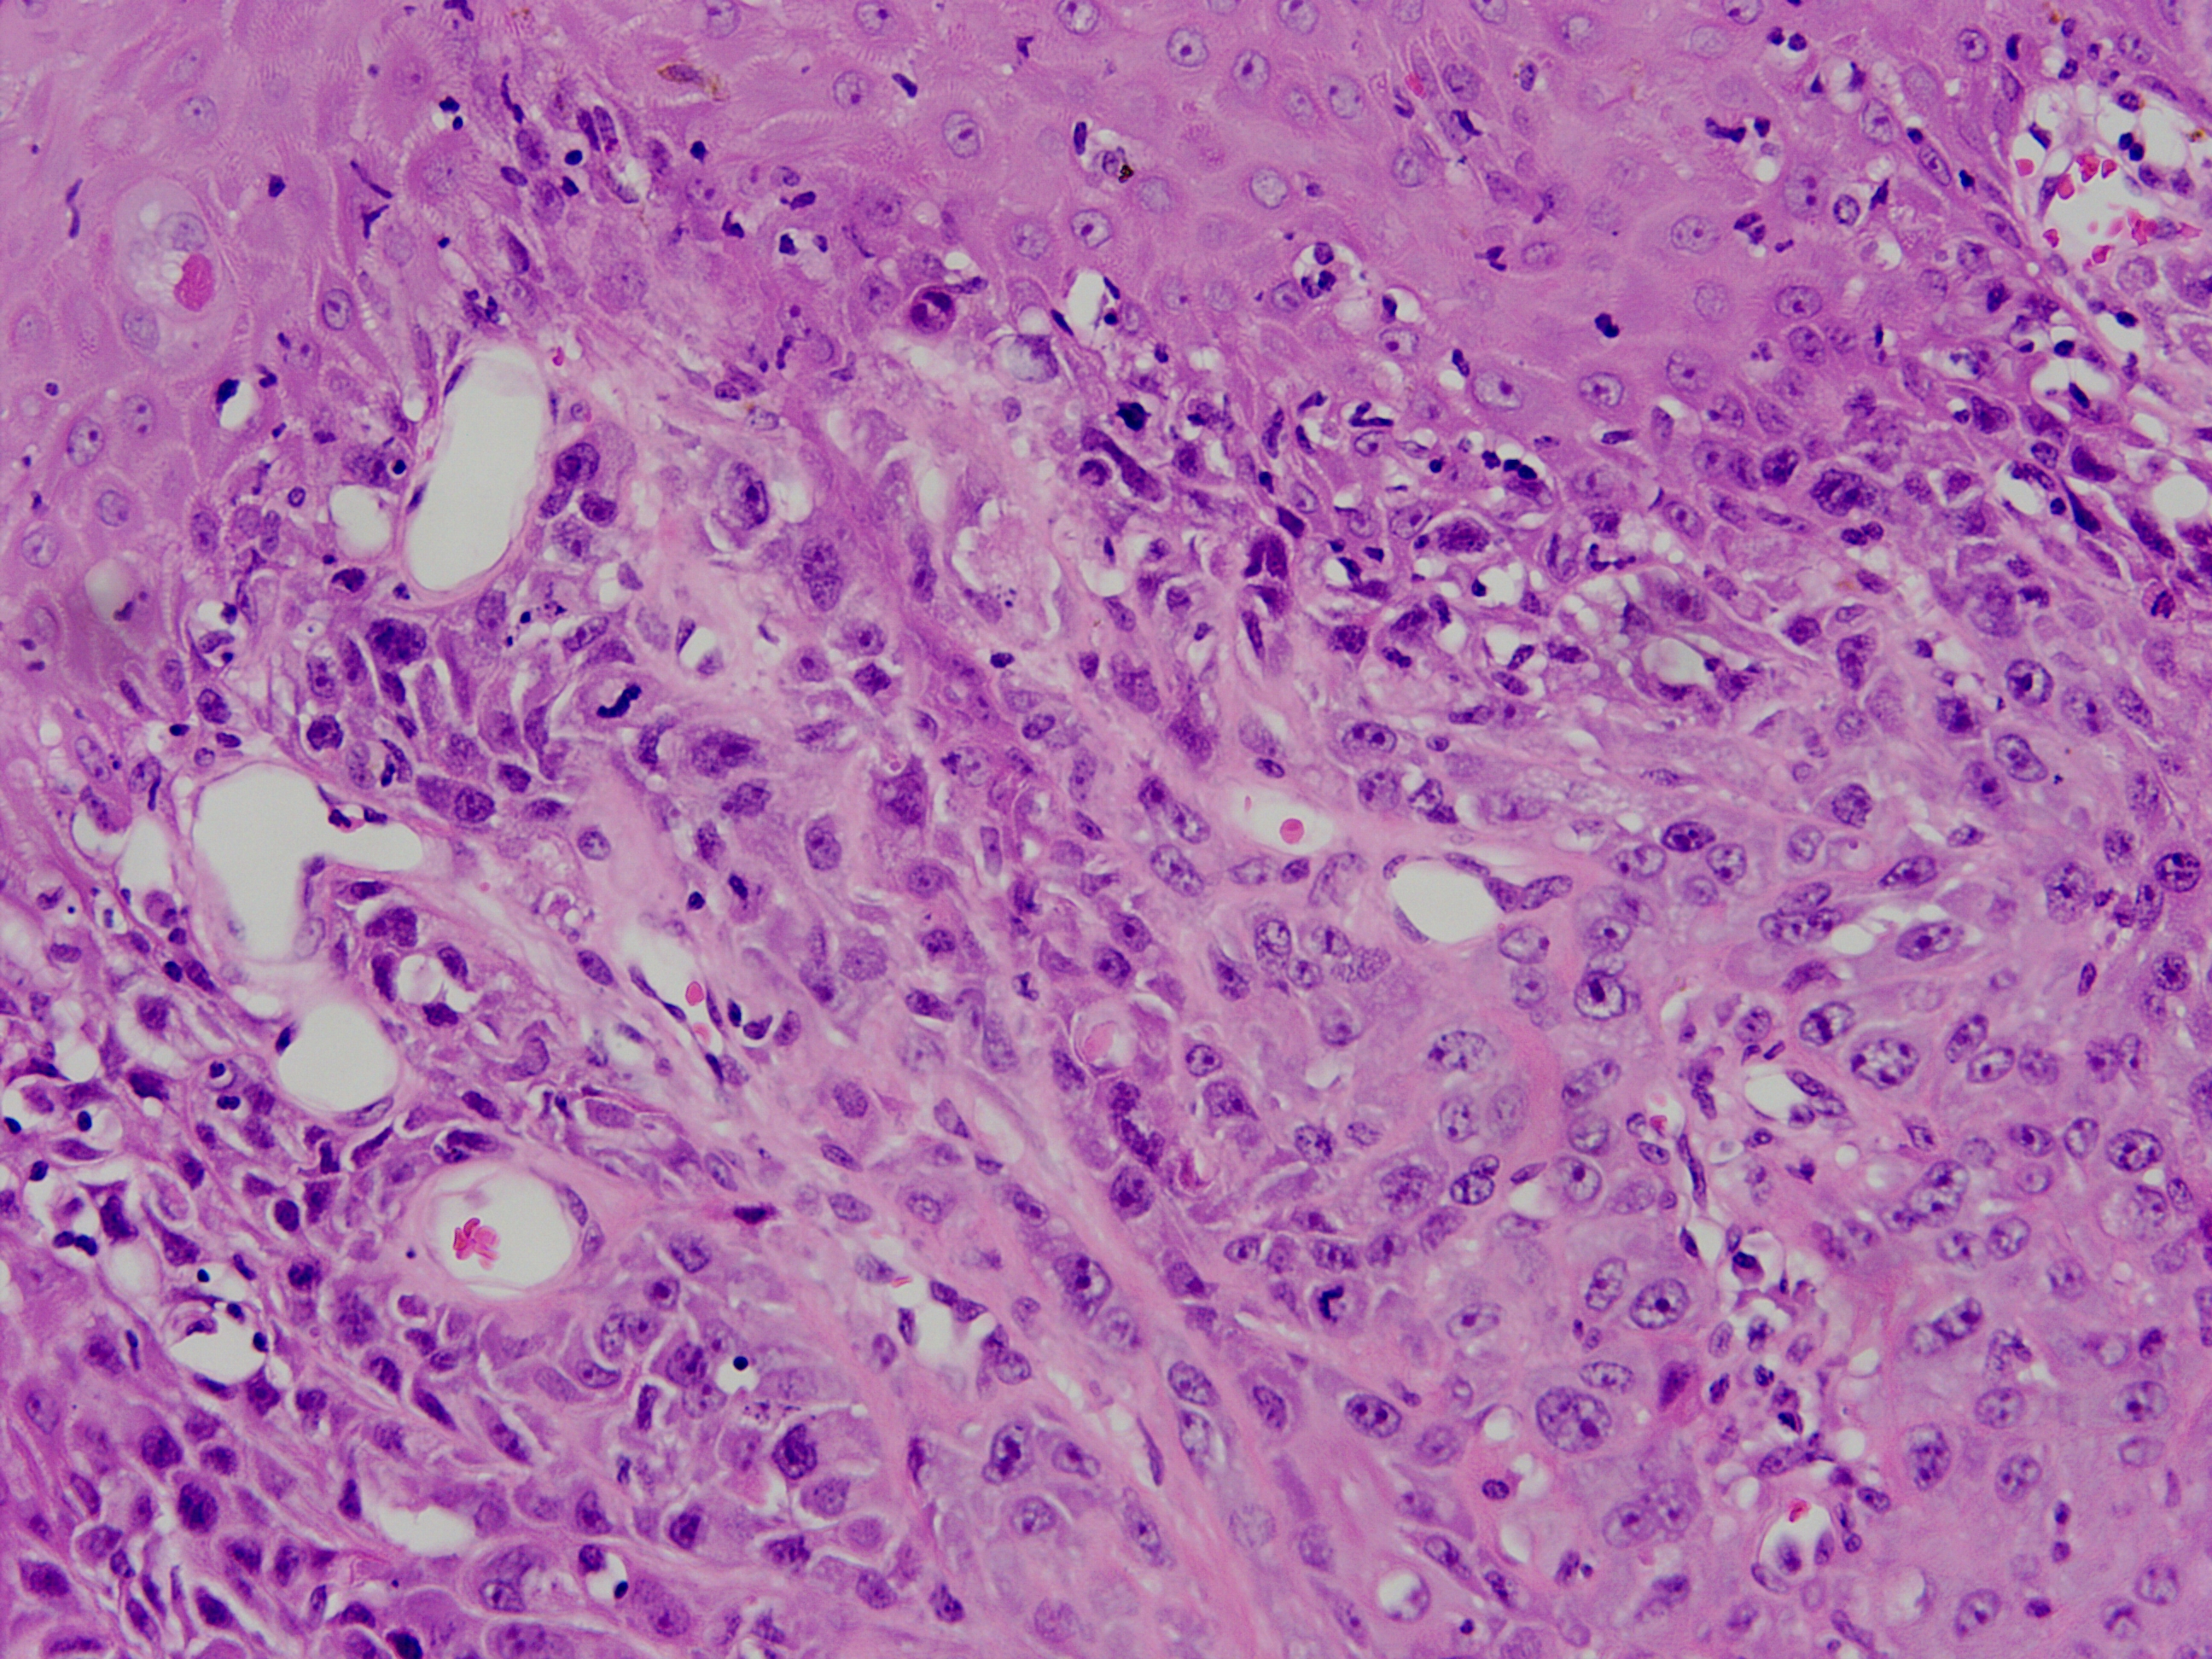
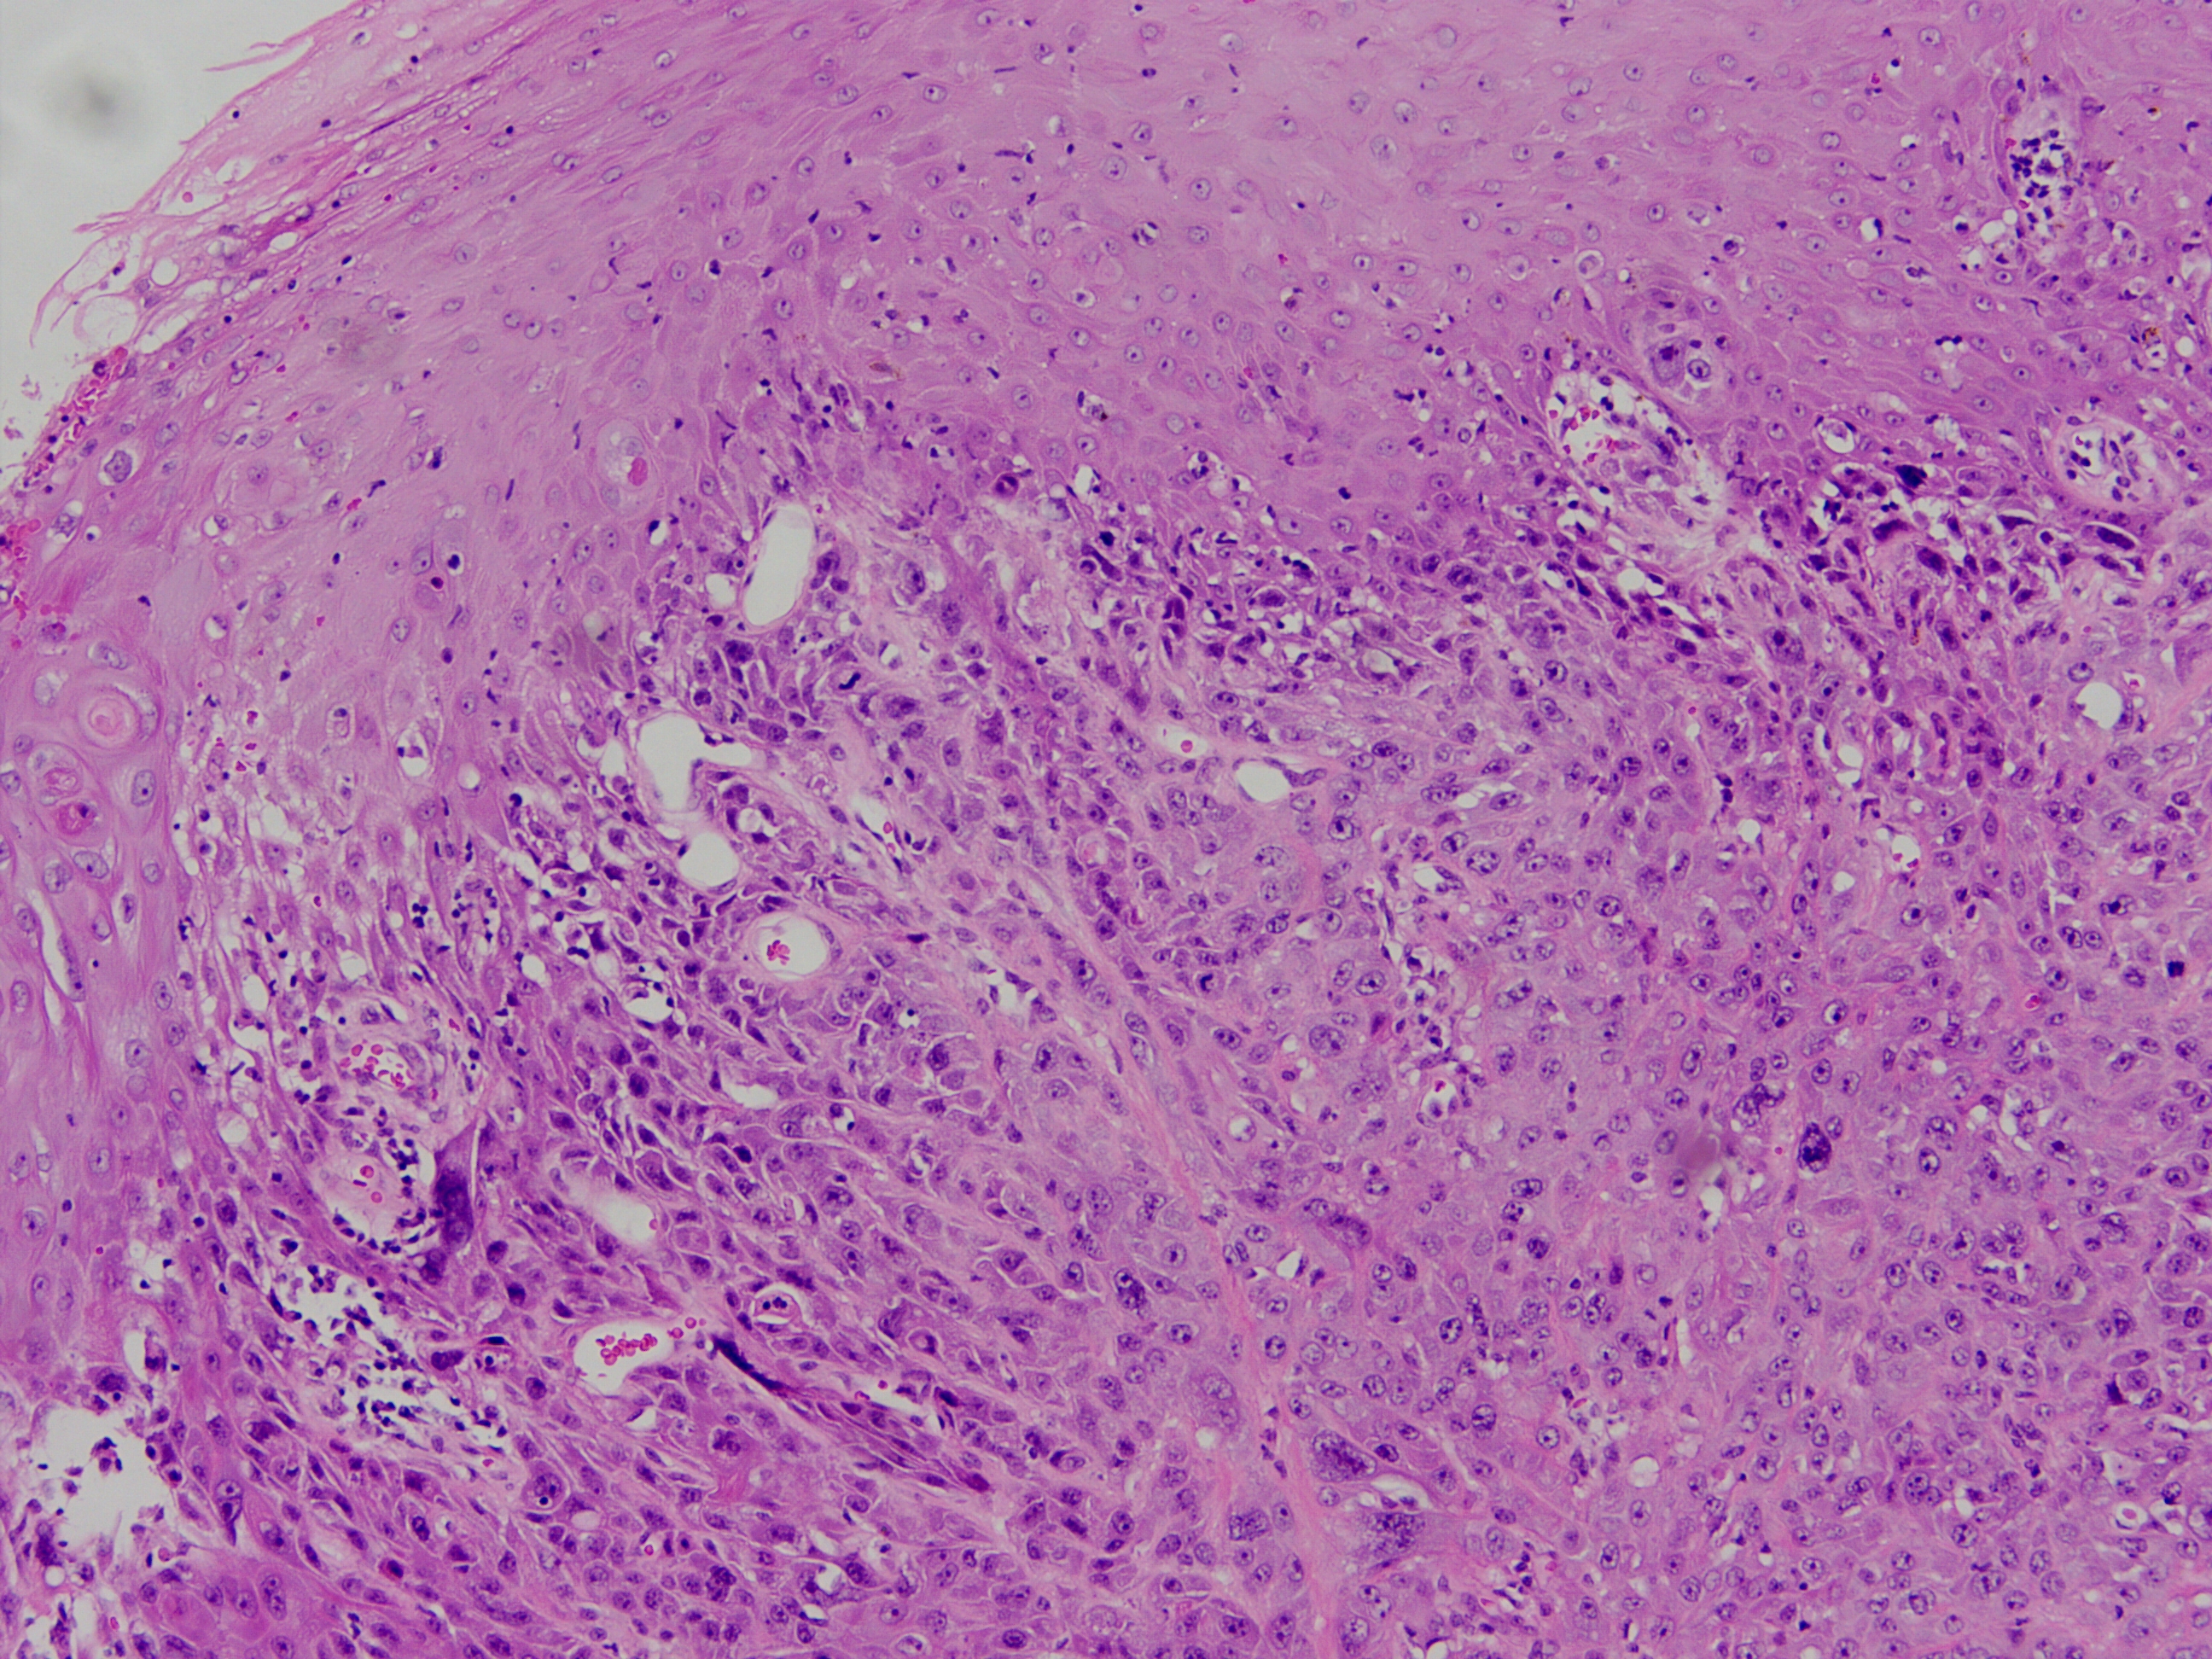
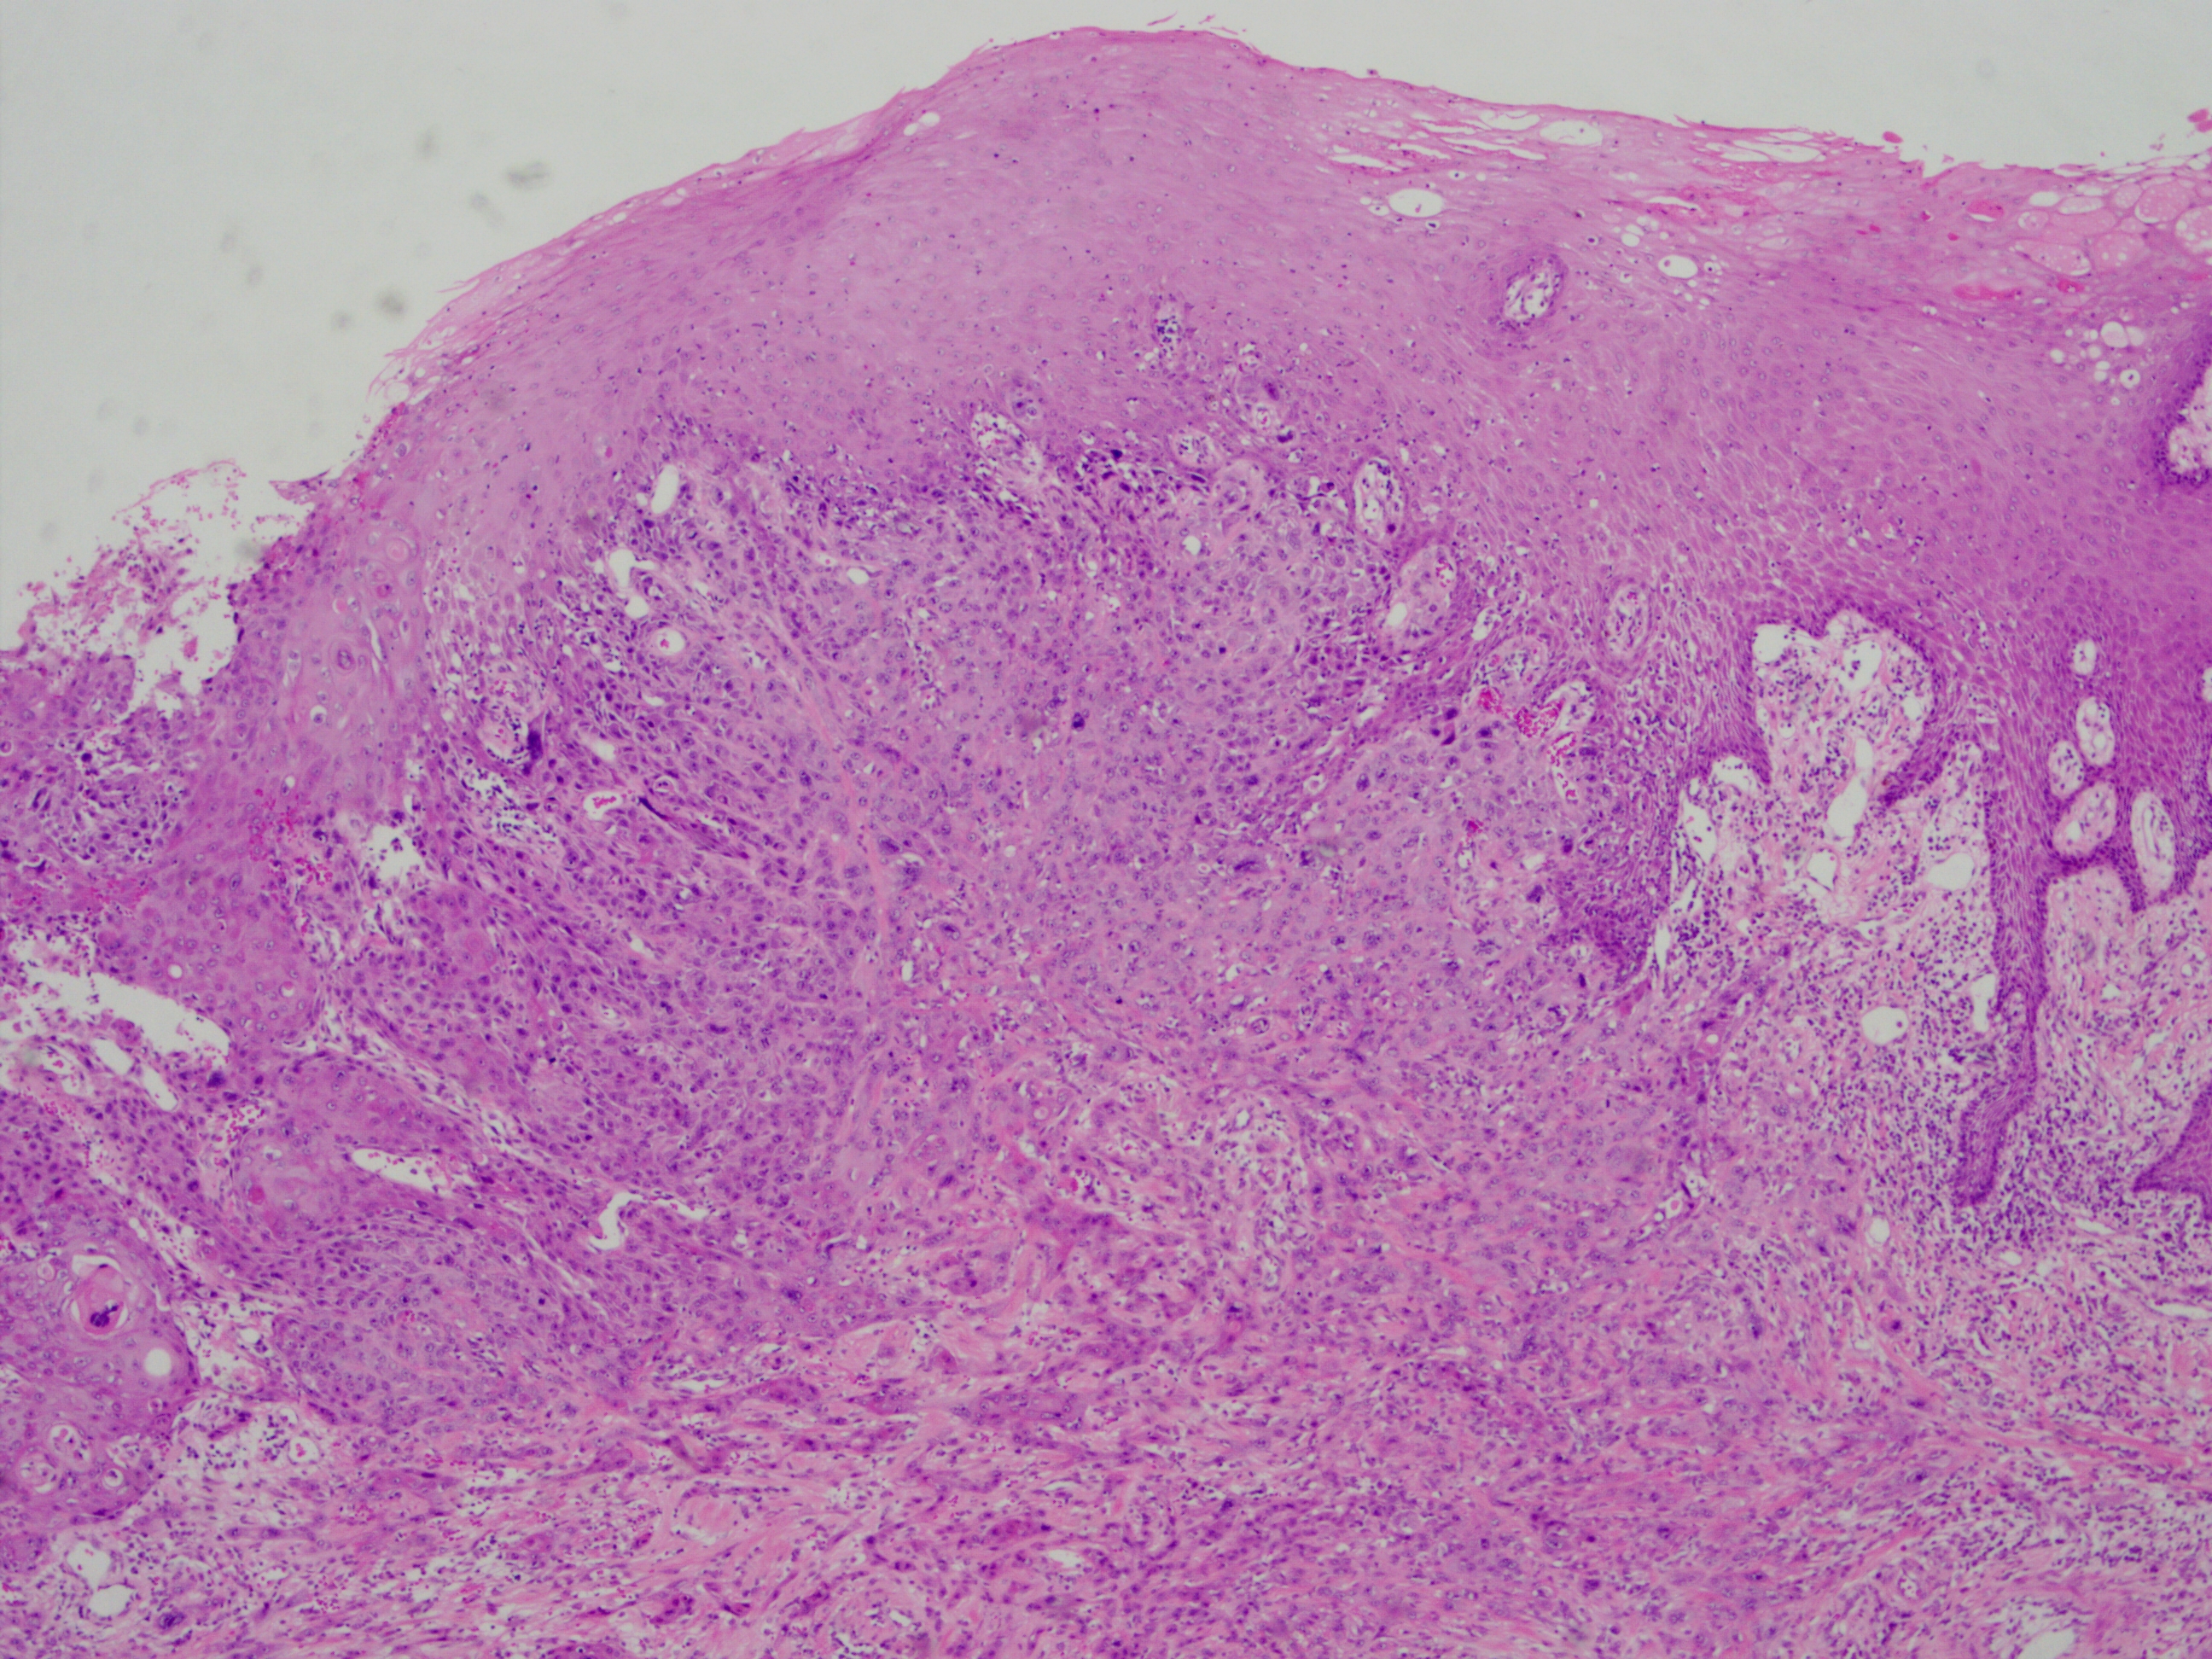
Histology of a lesion of the tongue (H&E). The pathologist photographed the tumor at original magnifications of x200, x100 and x40, in that order.
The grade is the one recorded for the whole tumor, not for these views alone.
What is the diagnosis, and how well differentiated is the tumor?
Squamous cell carcinoma, poorly differentiated.